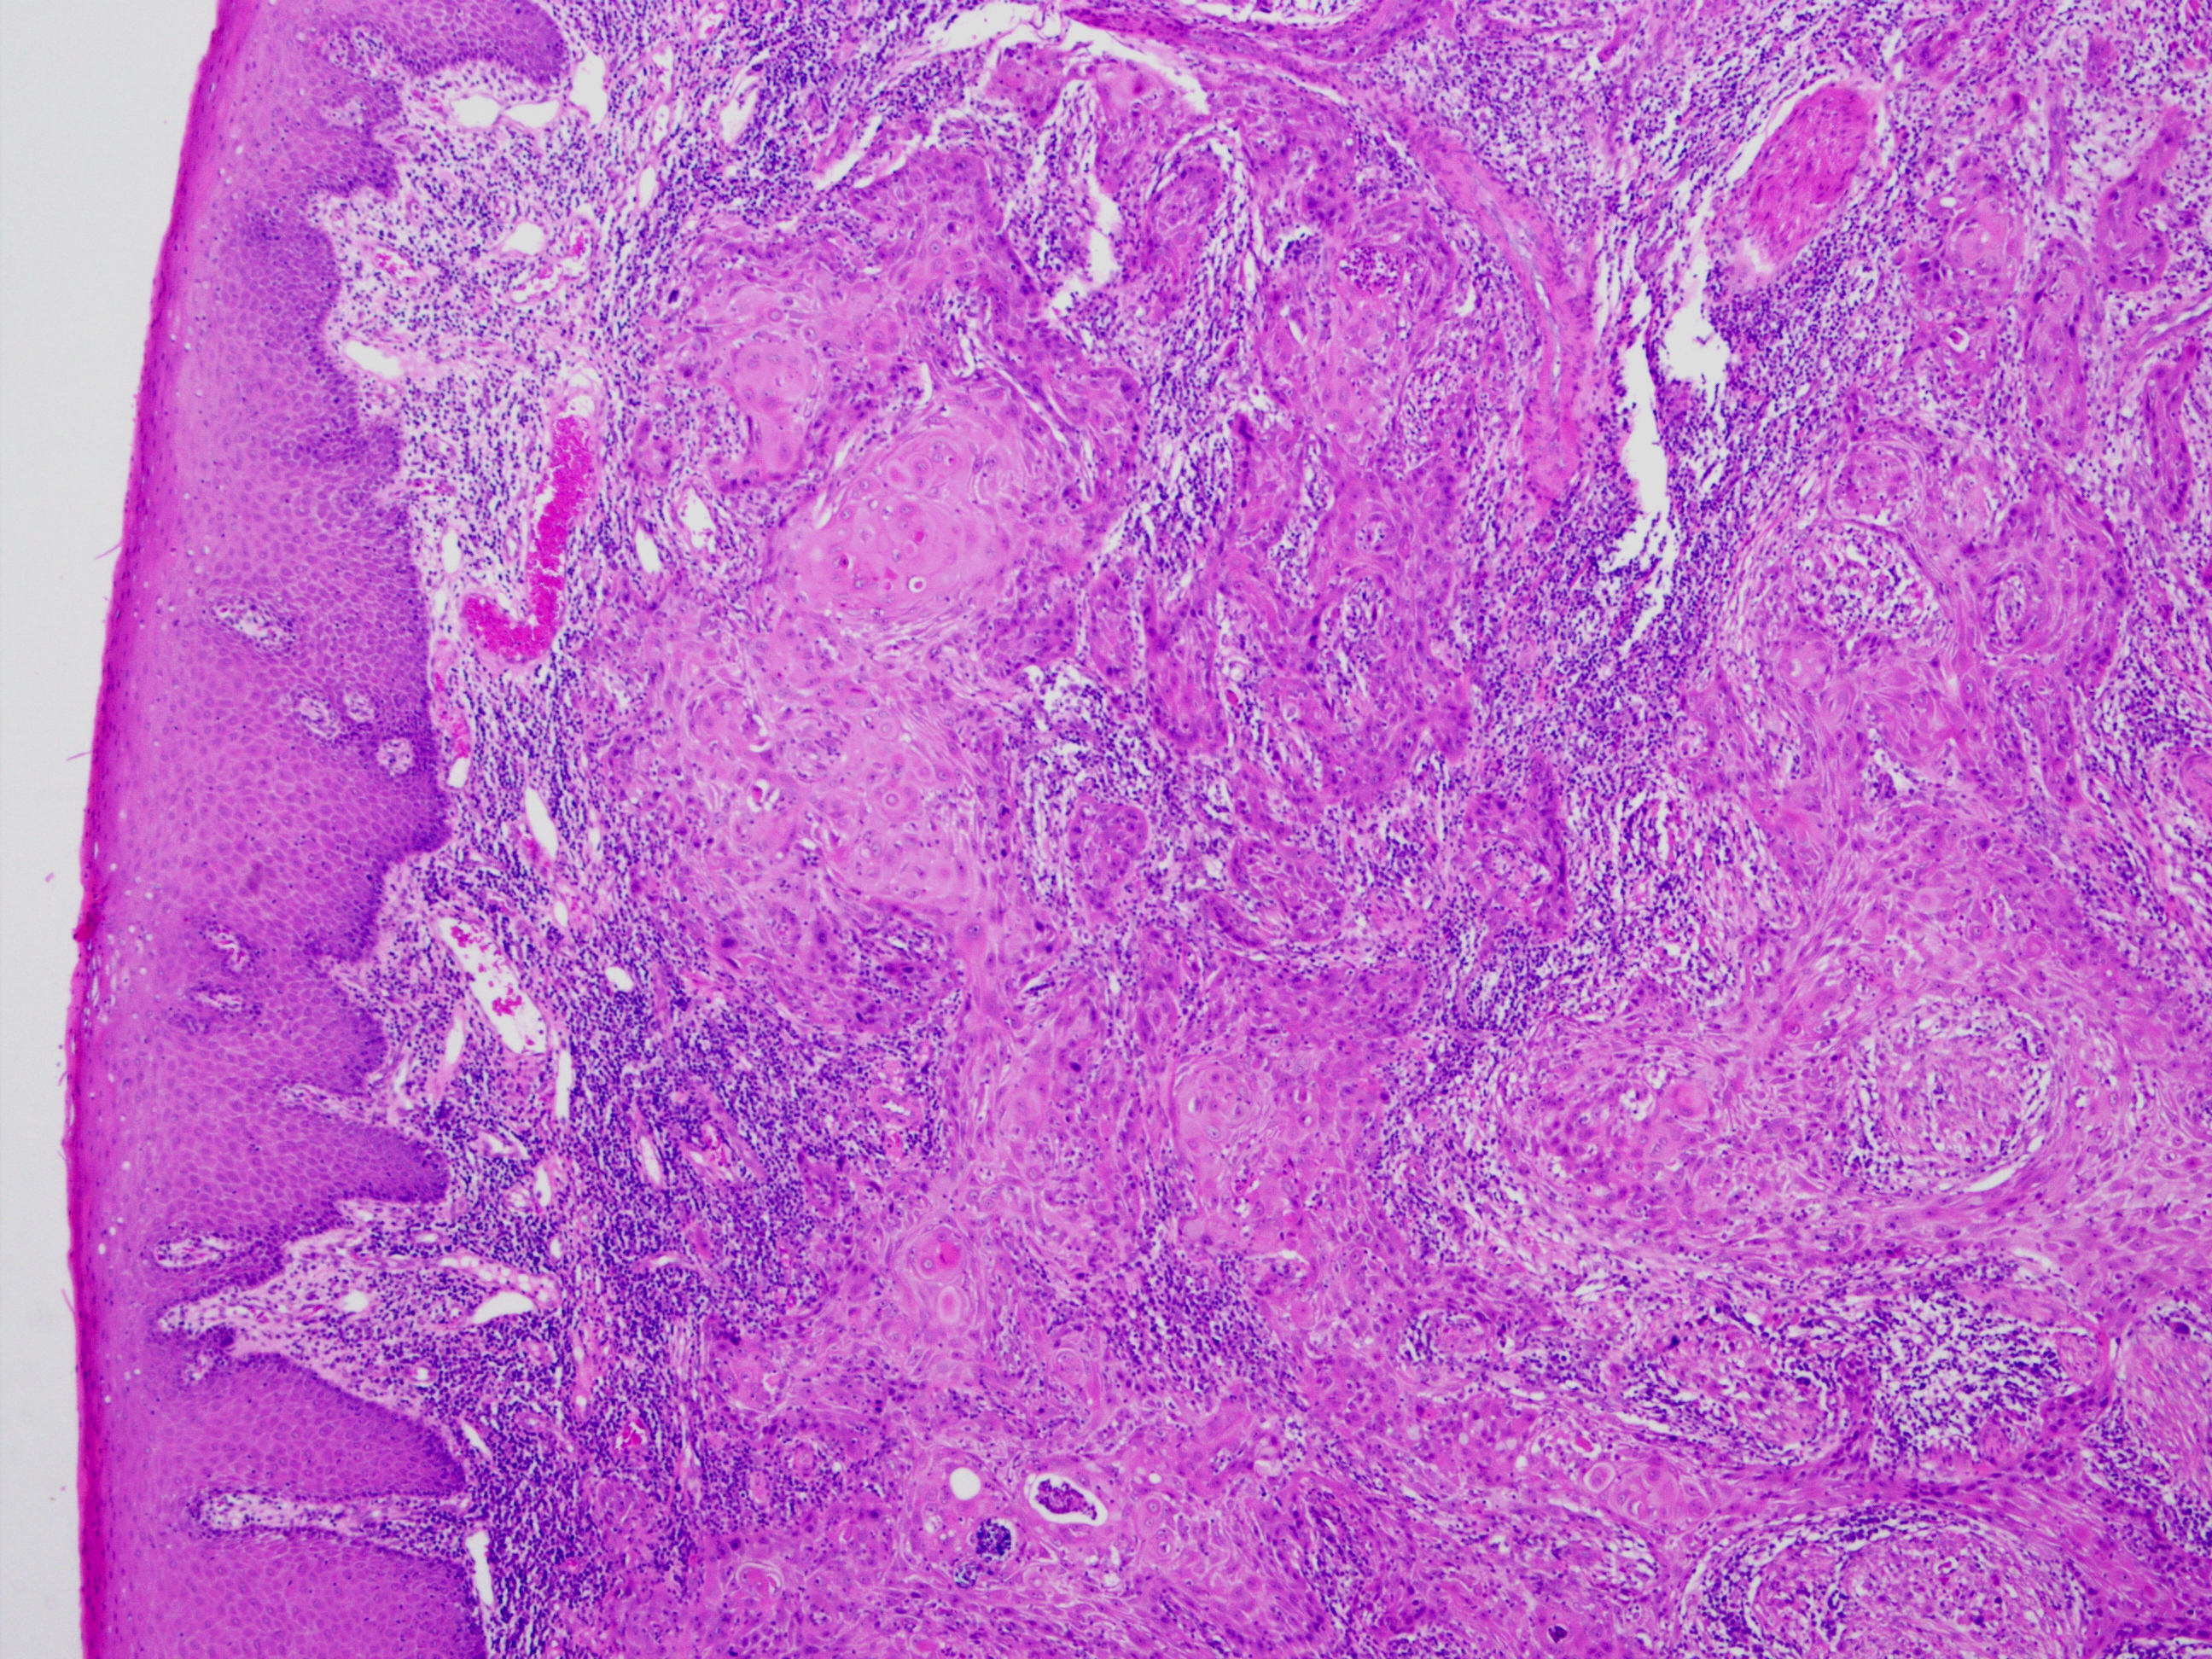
View 1: 4x objective.
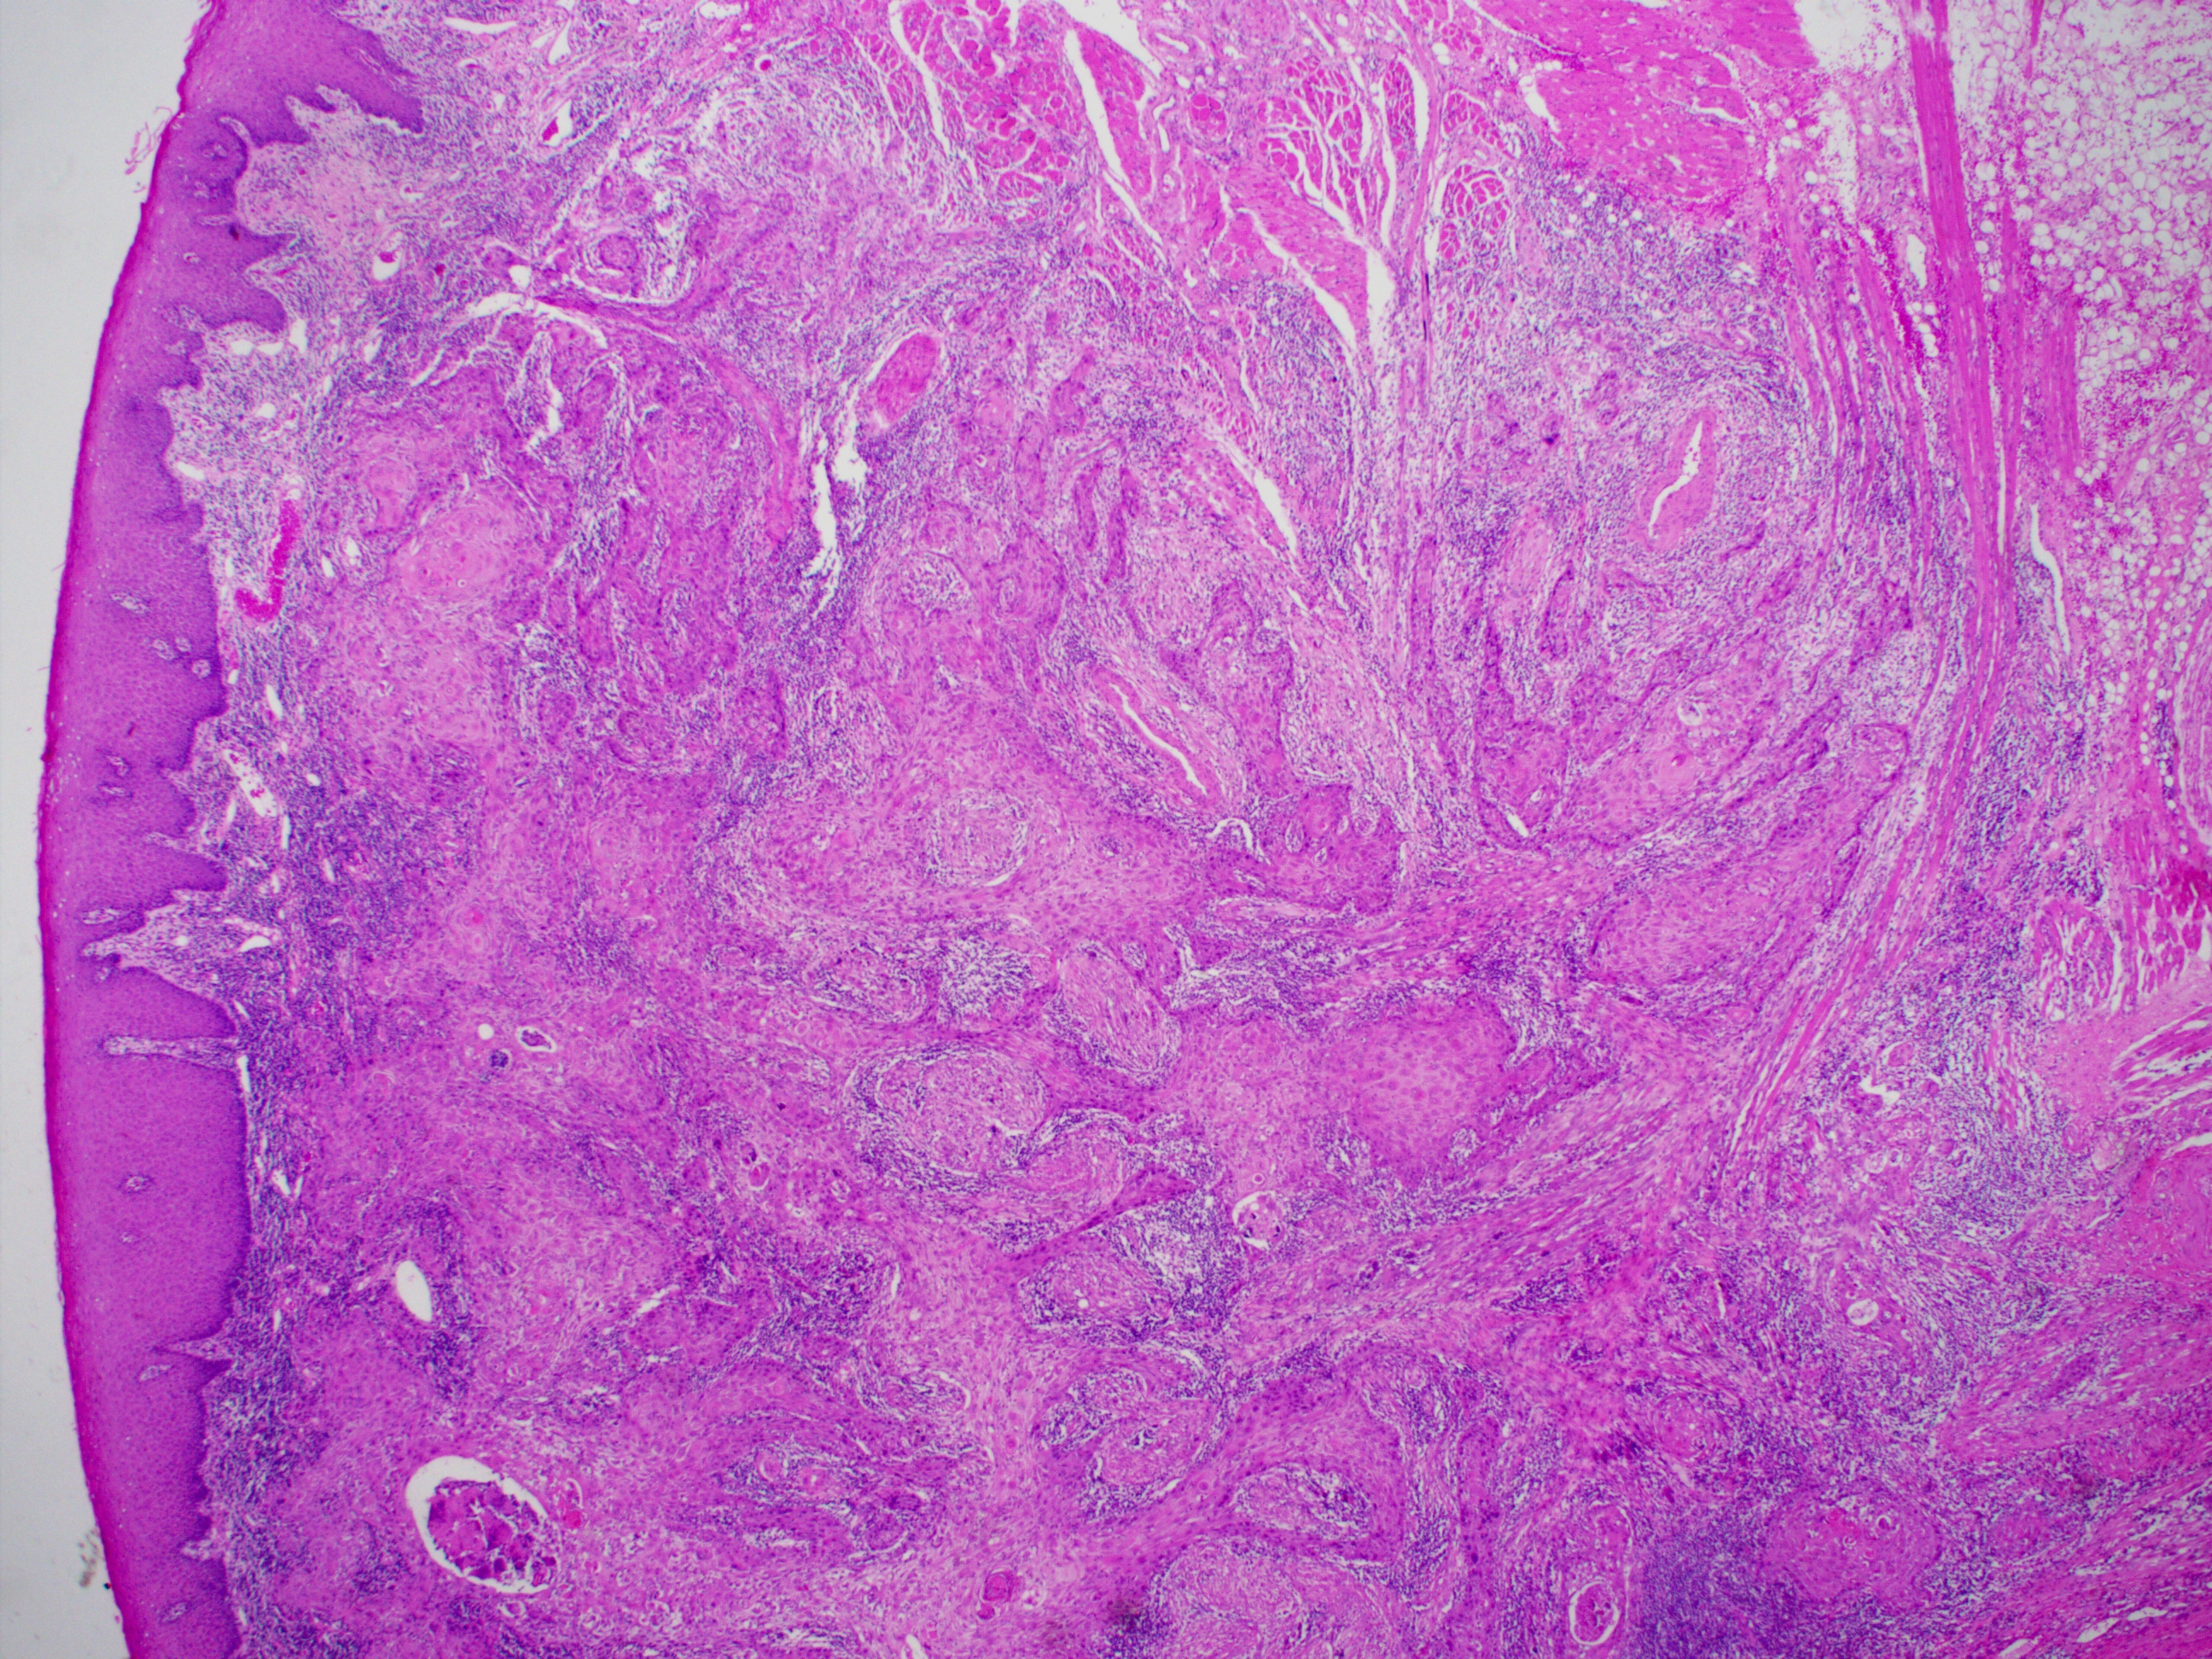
View 2: 2x objective.
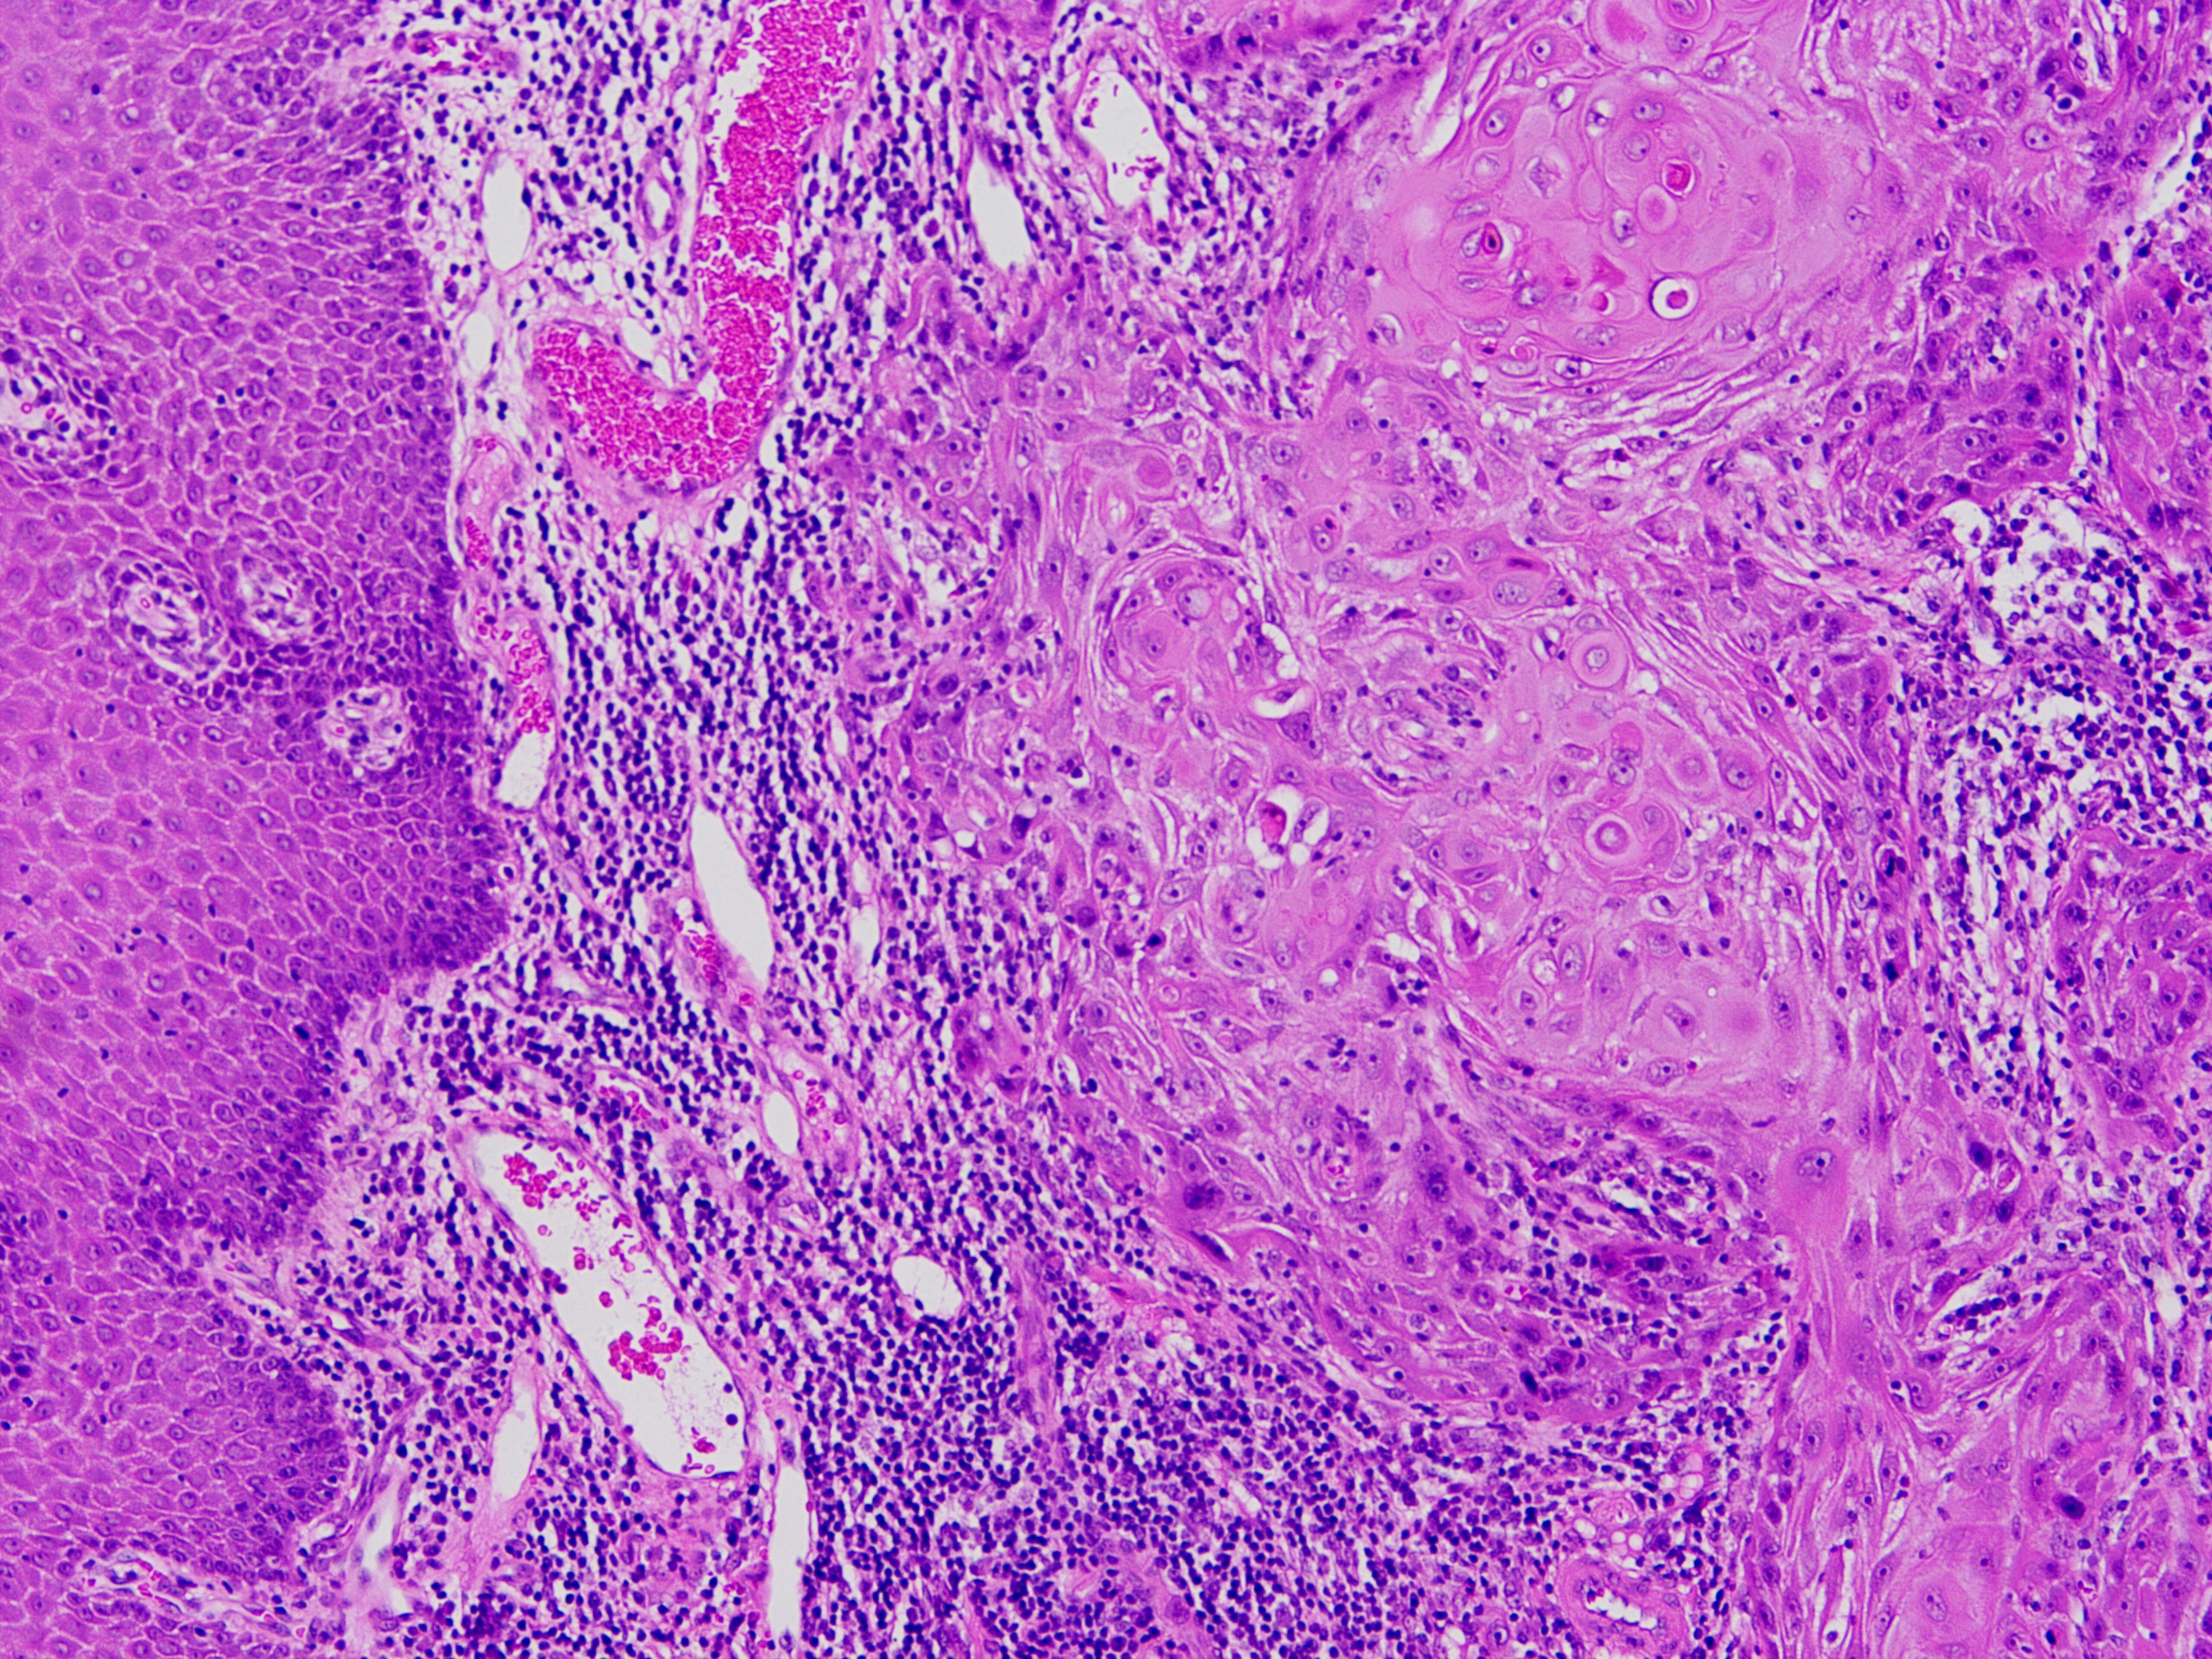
View 3: 10x objective.
Histology of a lesion of the tongue (H&E). The pathologist photographed the lesion.
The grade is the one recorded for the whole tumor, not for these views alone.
The patient's tumor was reported as squamous cell carcinoma (SCC), moderately differentiated.